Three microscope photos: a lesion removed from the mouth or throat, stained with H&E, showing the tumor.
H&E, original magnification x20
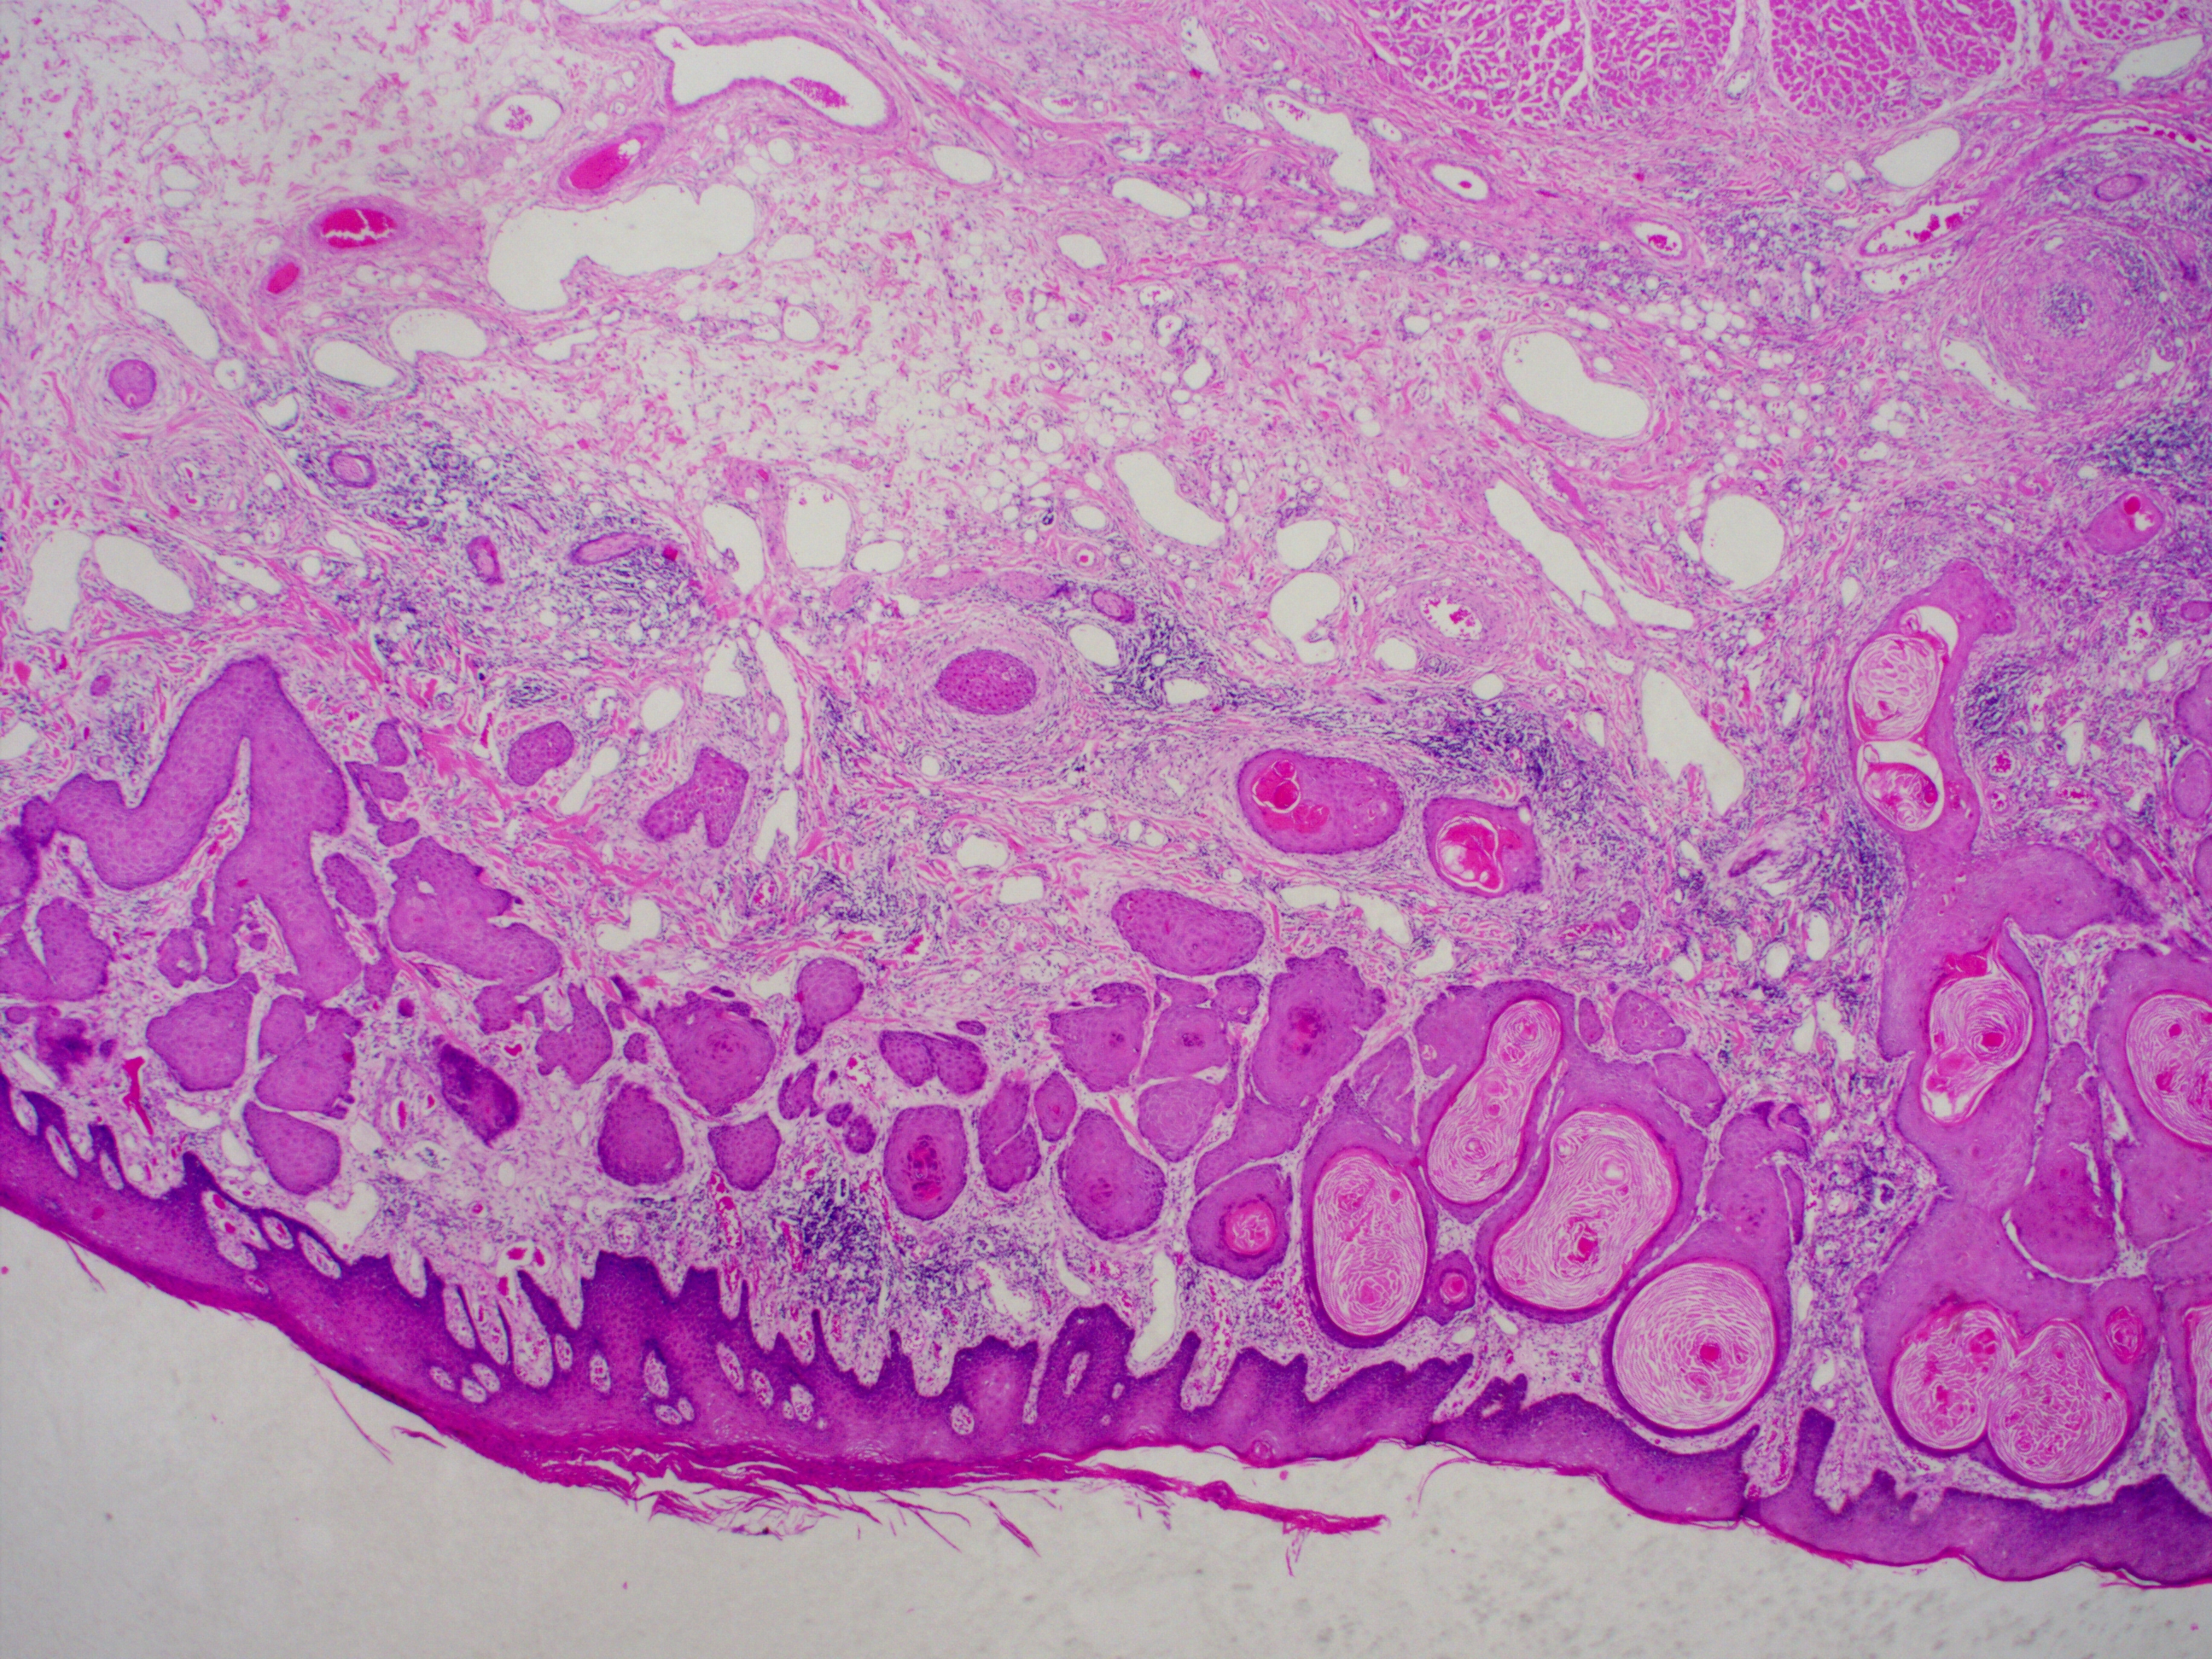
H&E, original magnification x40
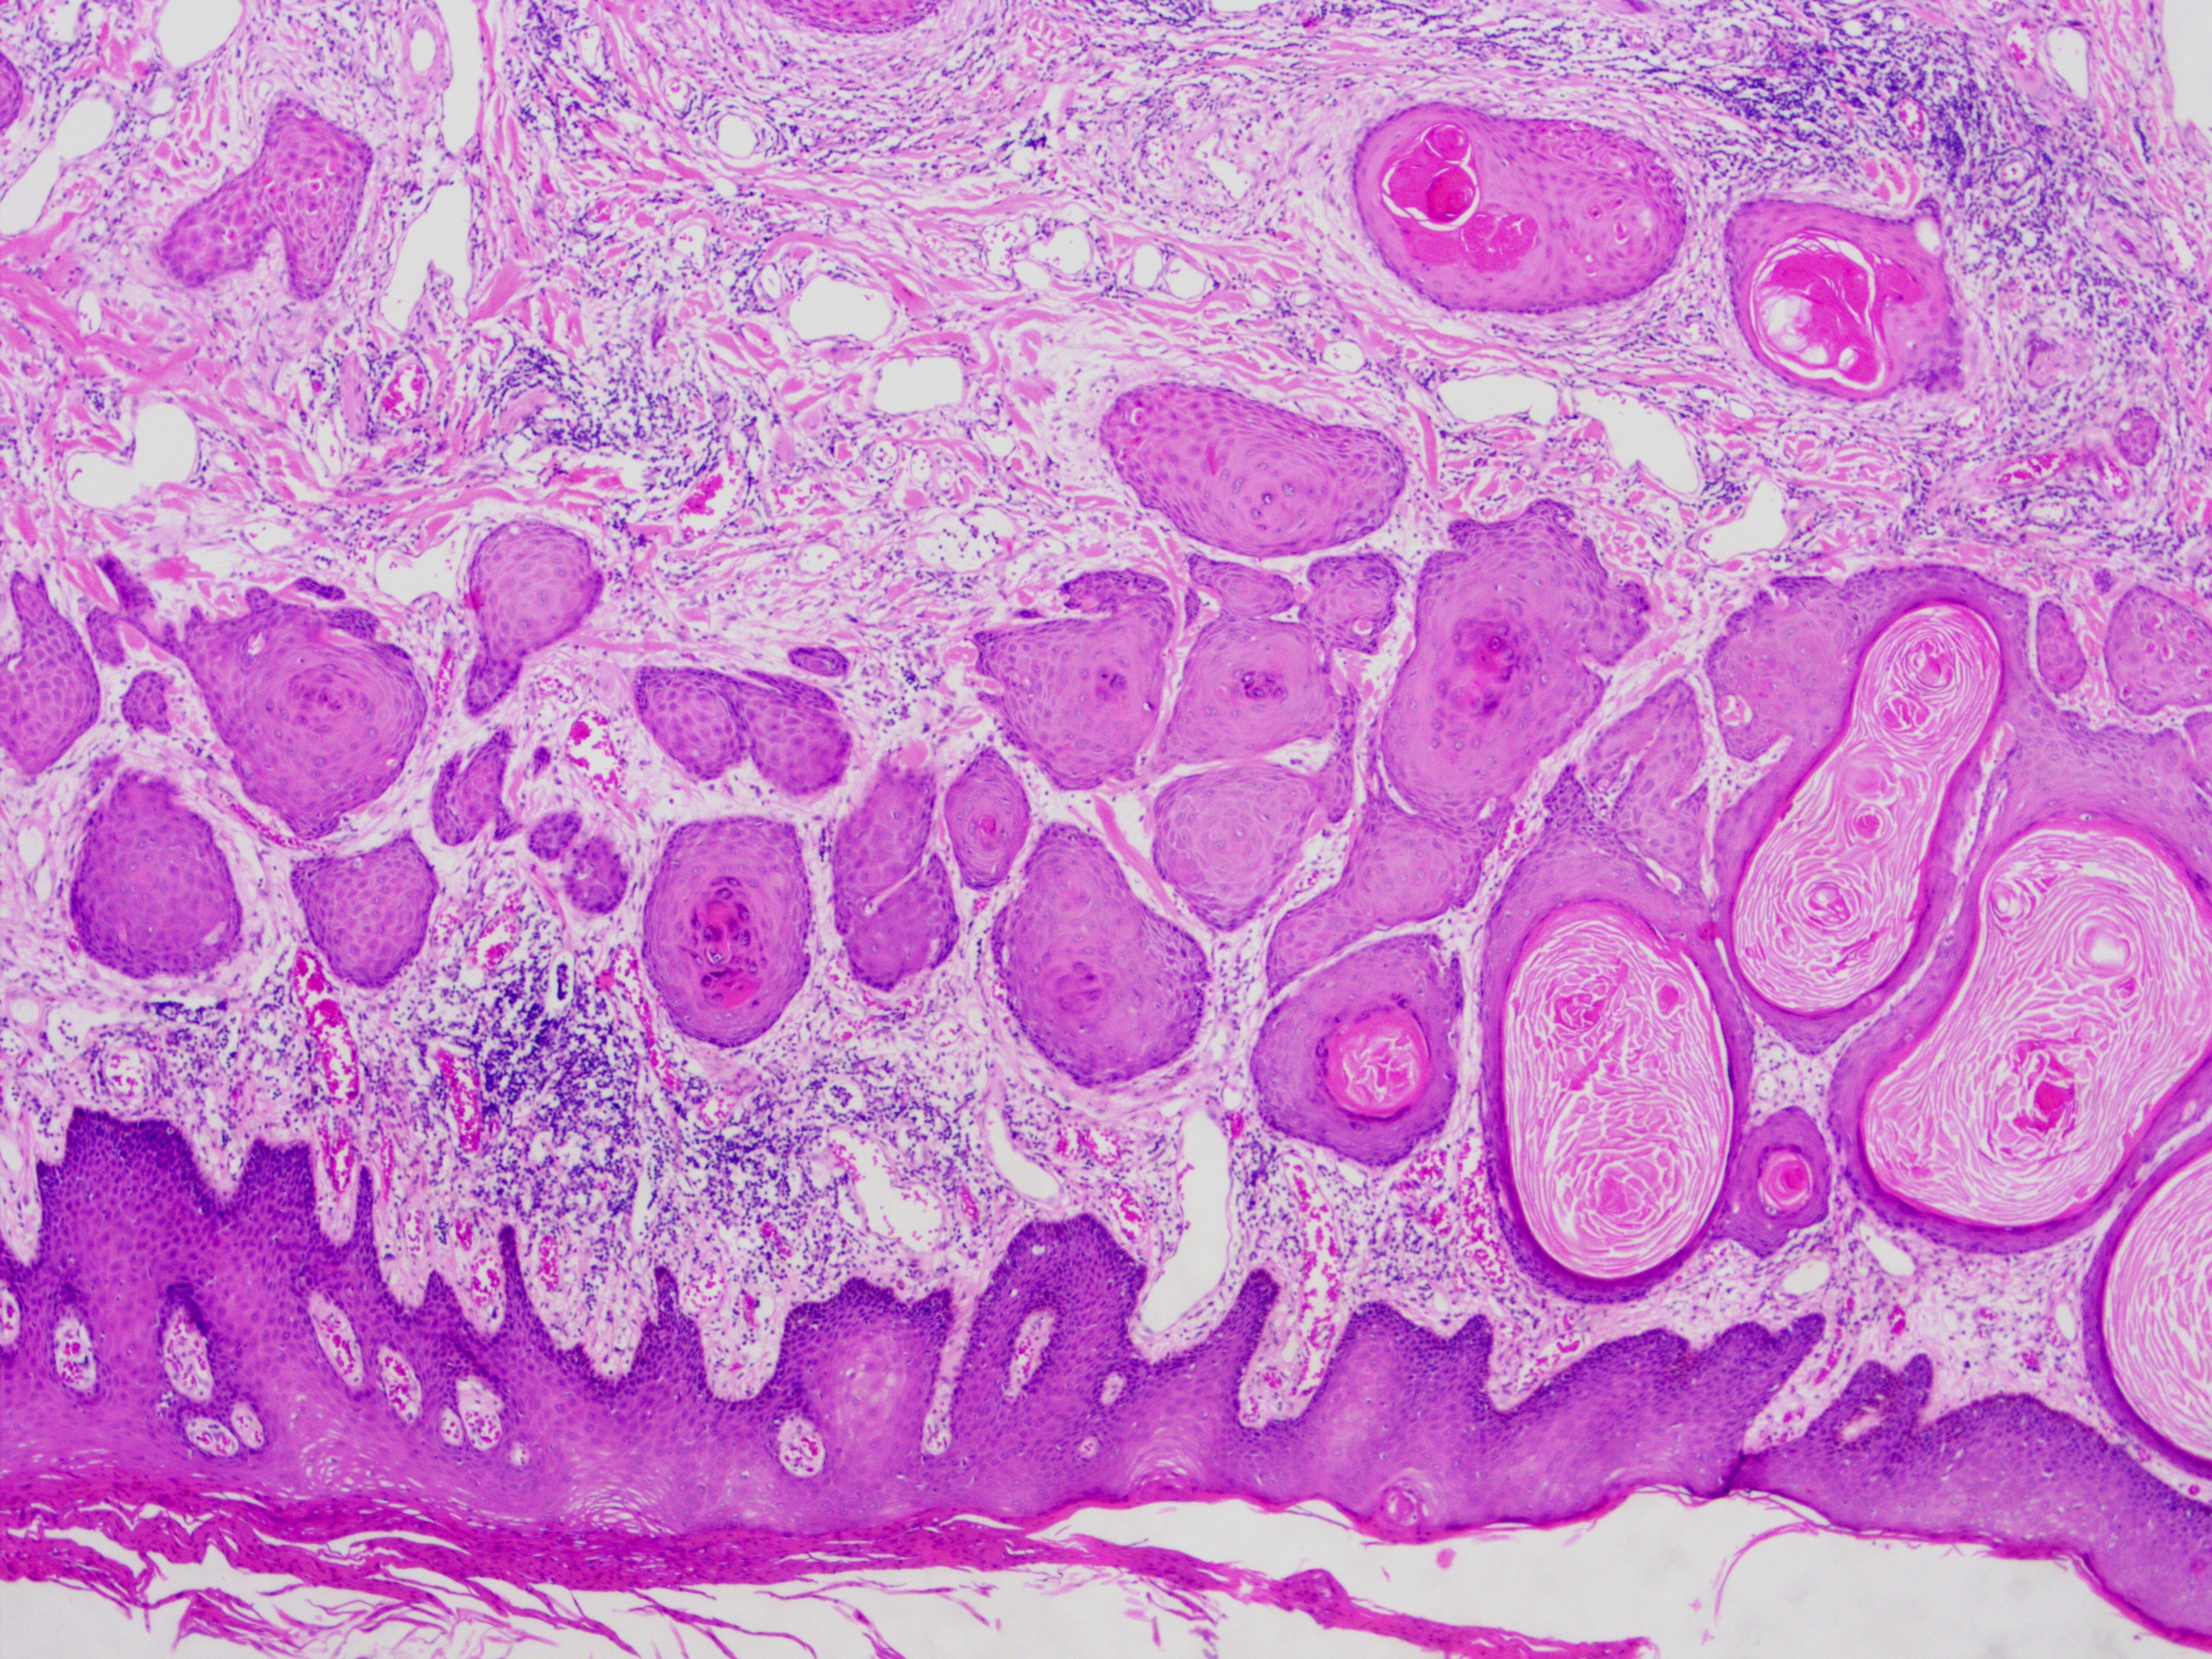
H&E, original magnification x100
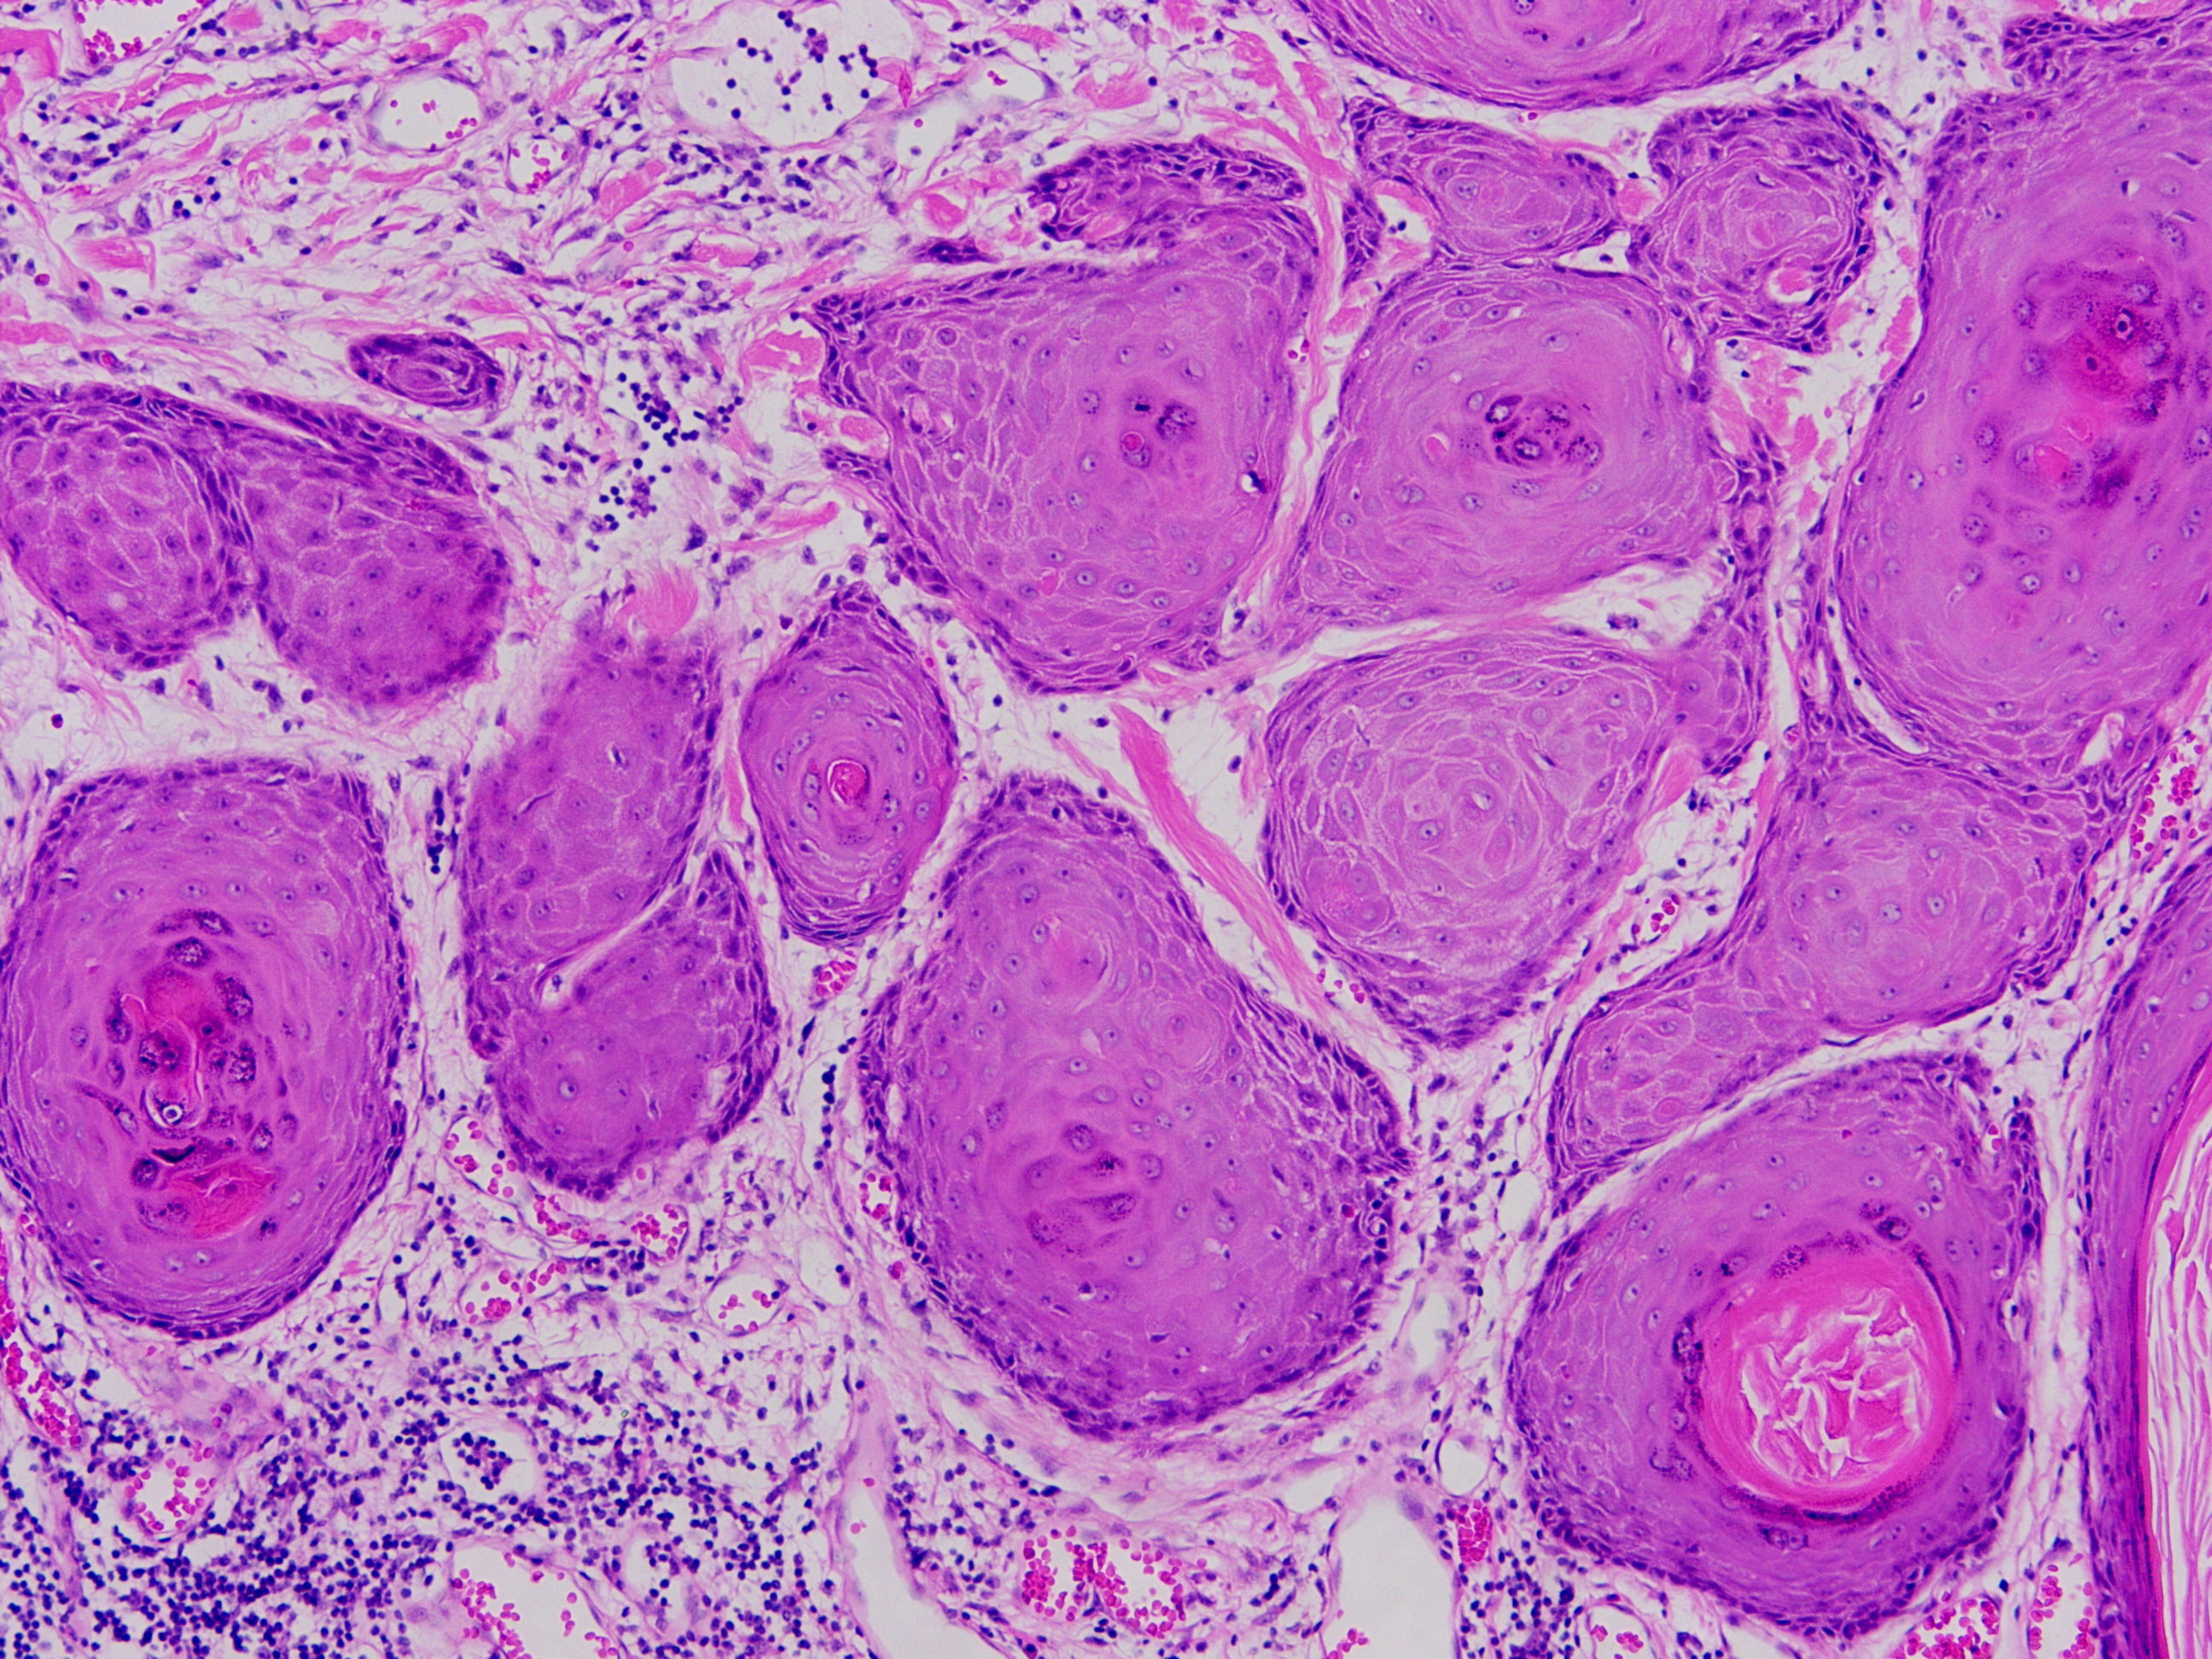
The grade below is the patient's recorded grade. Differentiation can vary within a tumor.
{
  "diagnosis": "squamous cell carcinoma",
  "differentiation": "well differentiated"
}